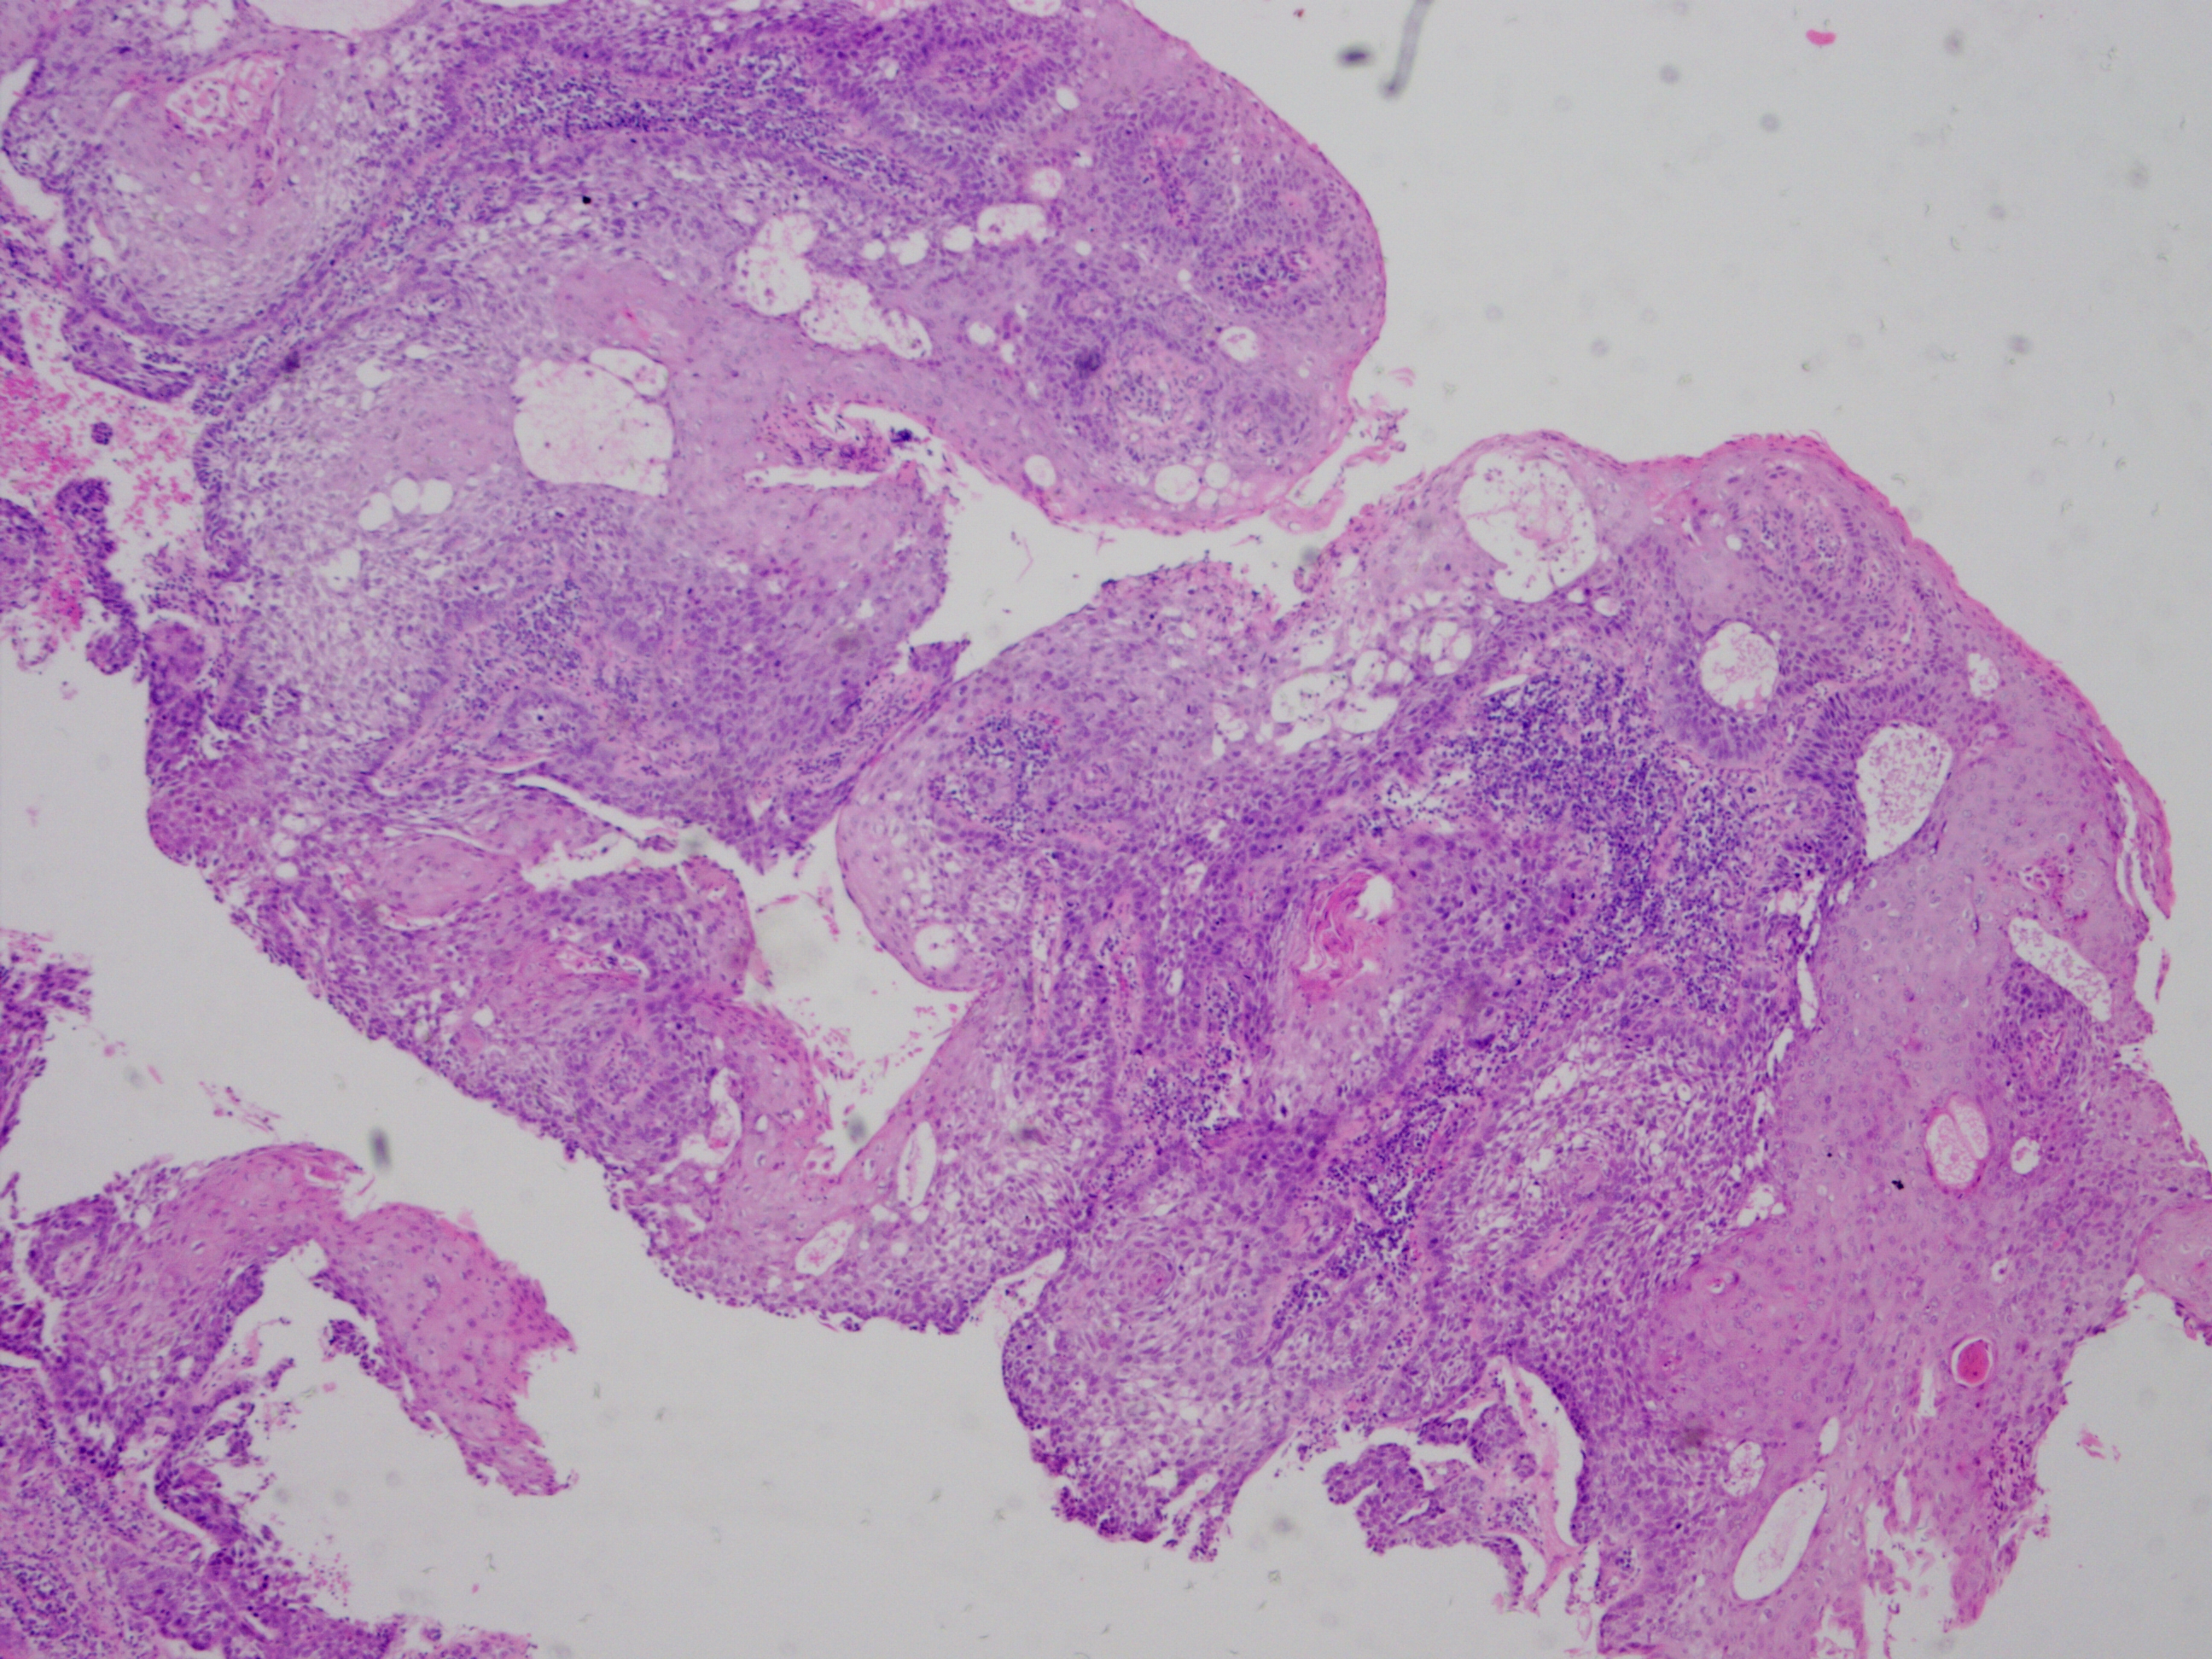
View 1: original magnification x40.
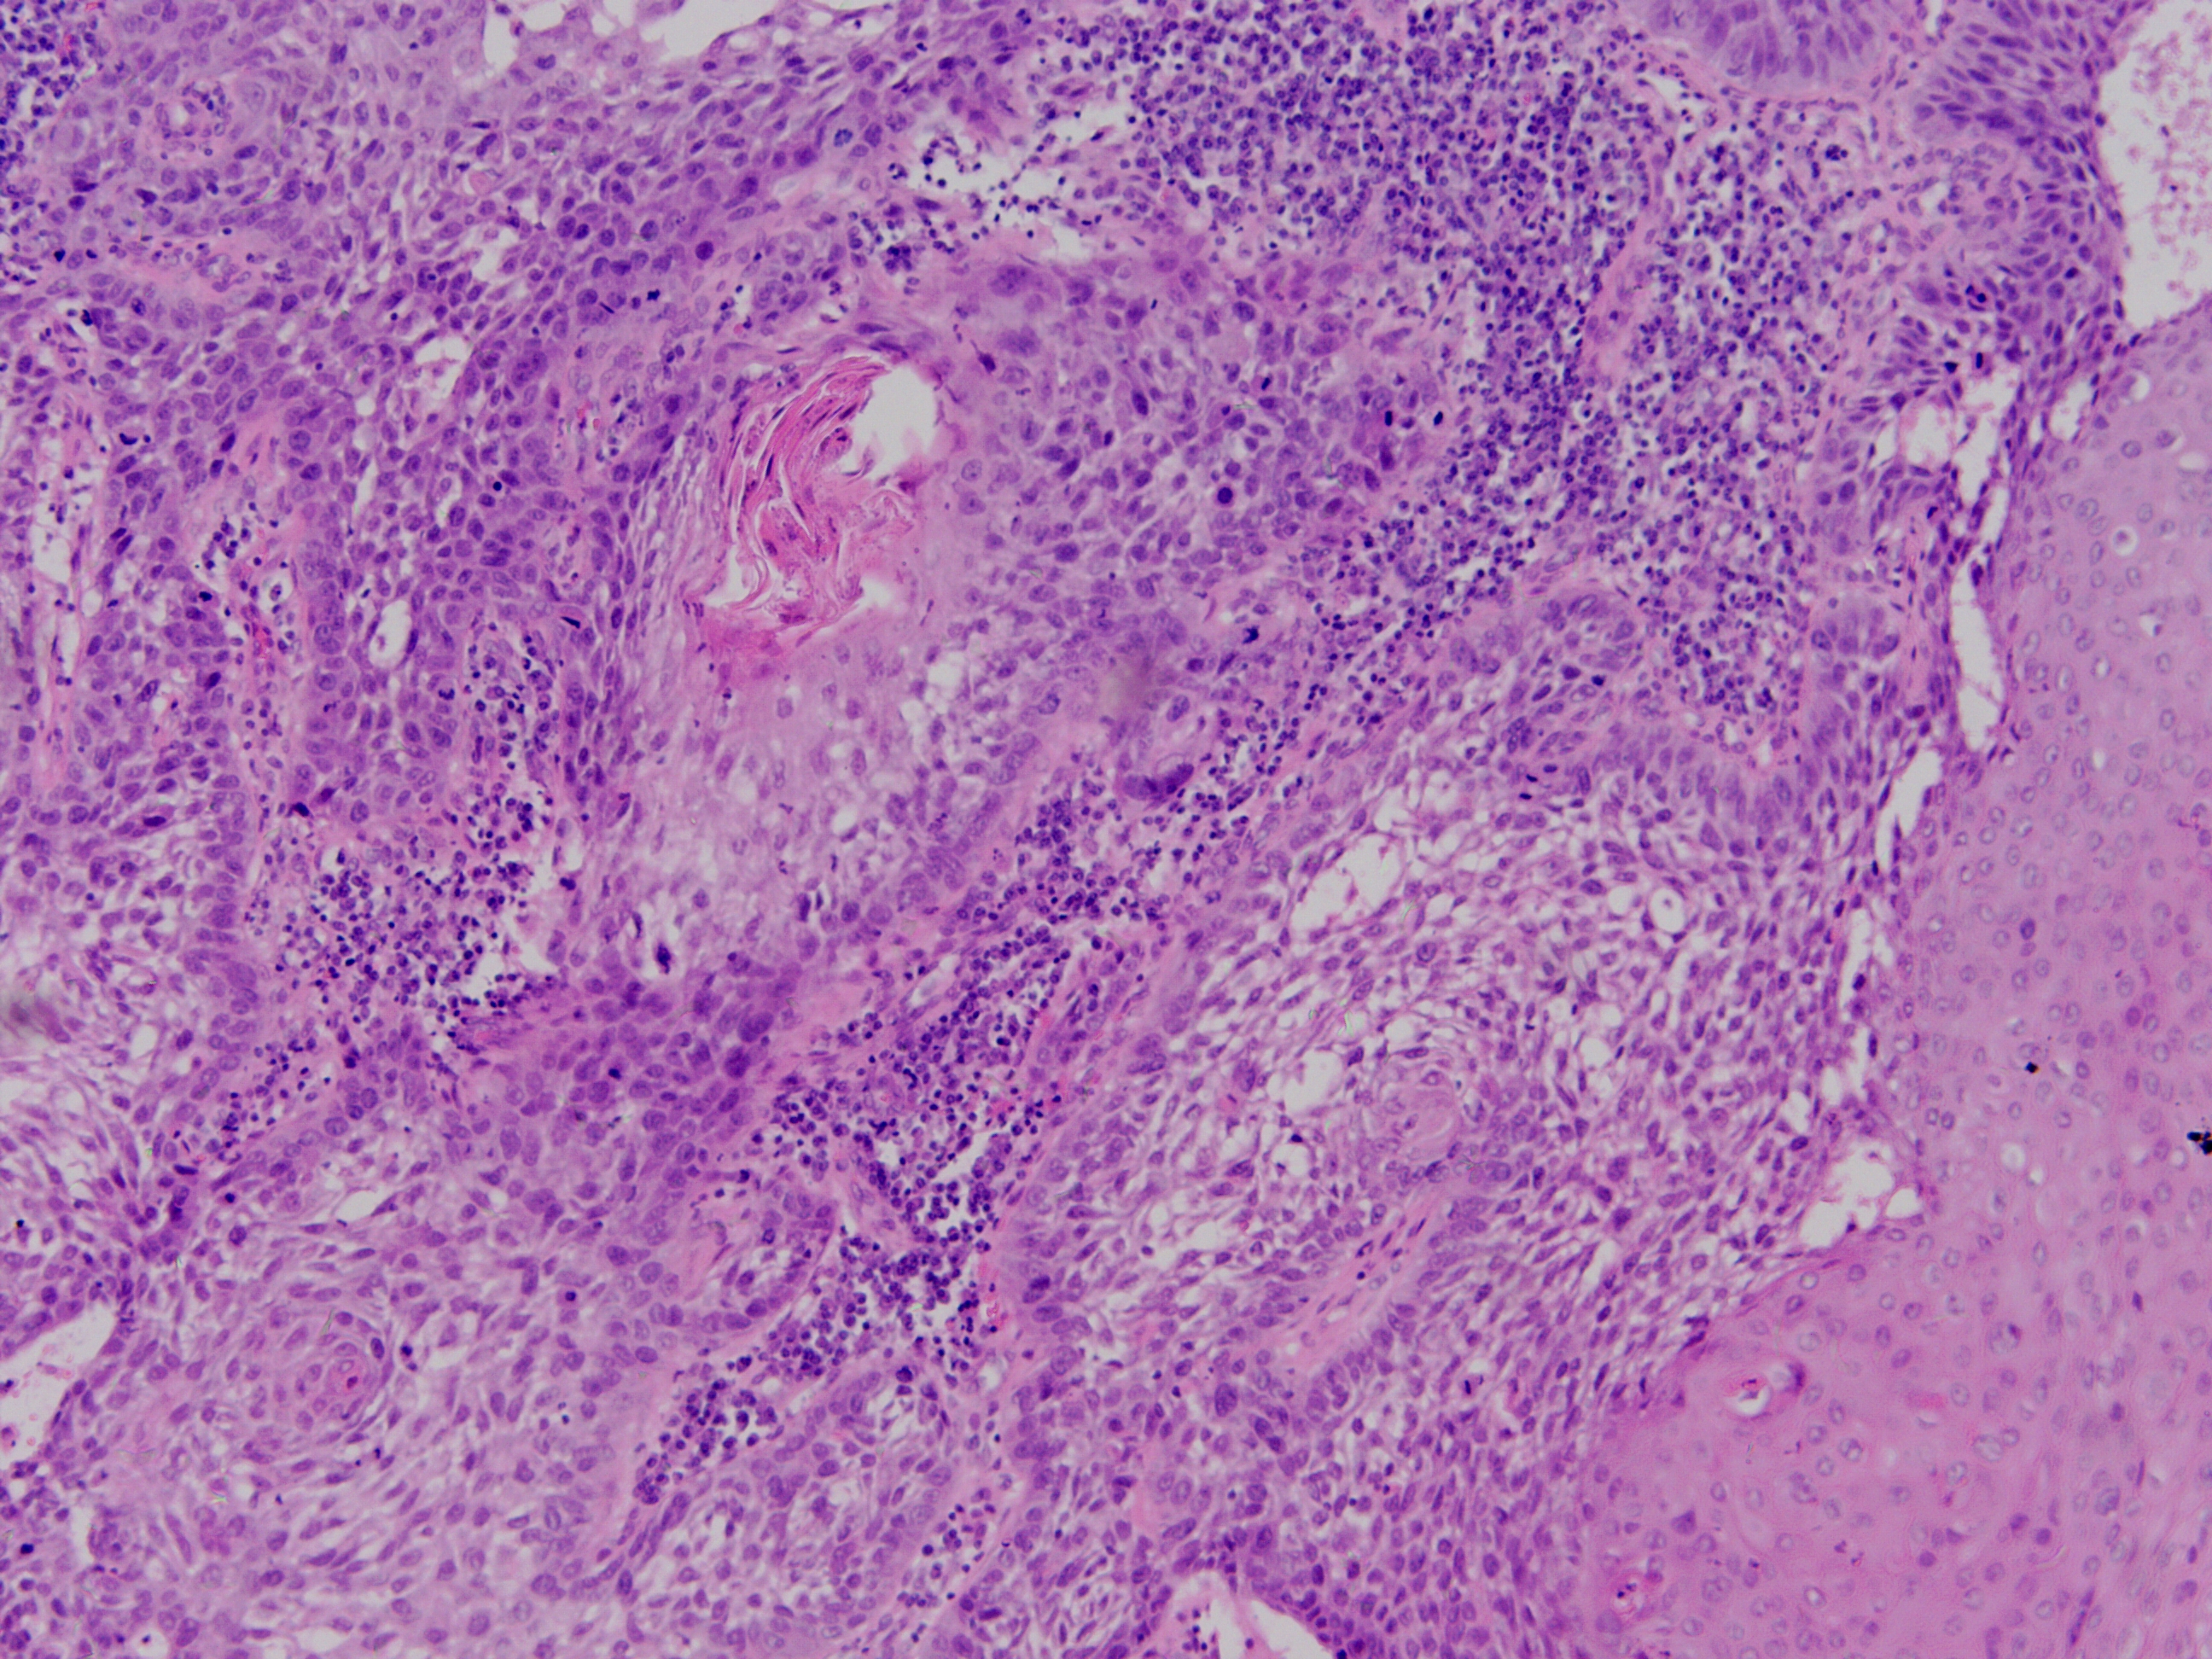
View 2: original magnification x100.
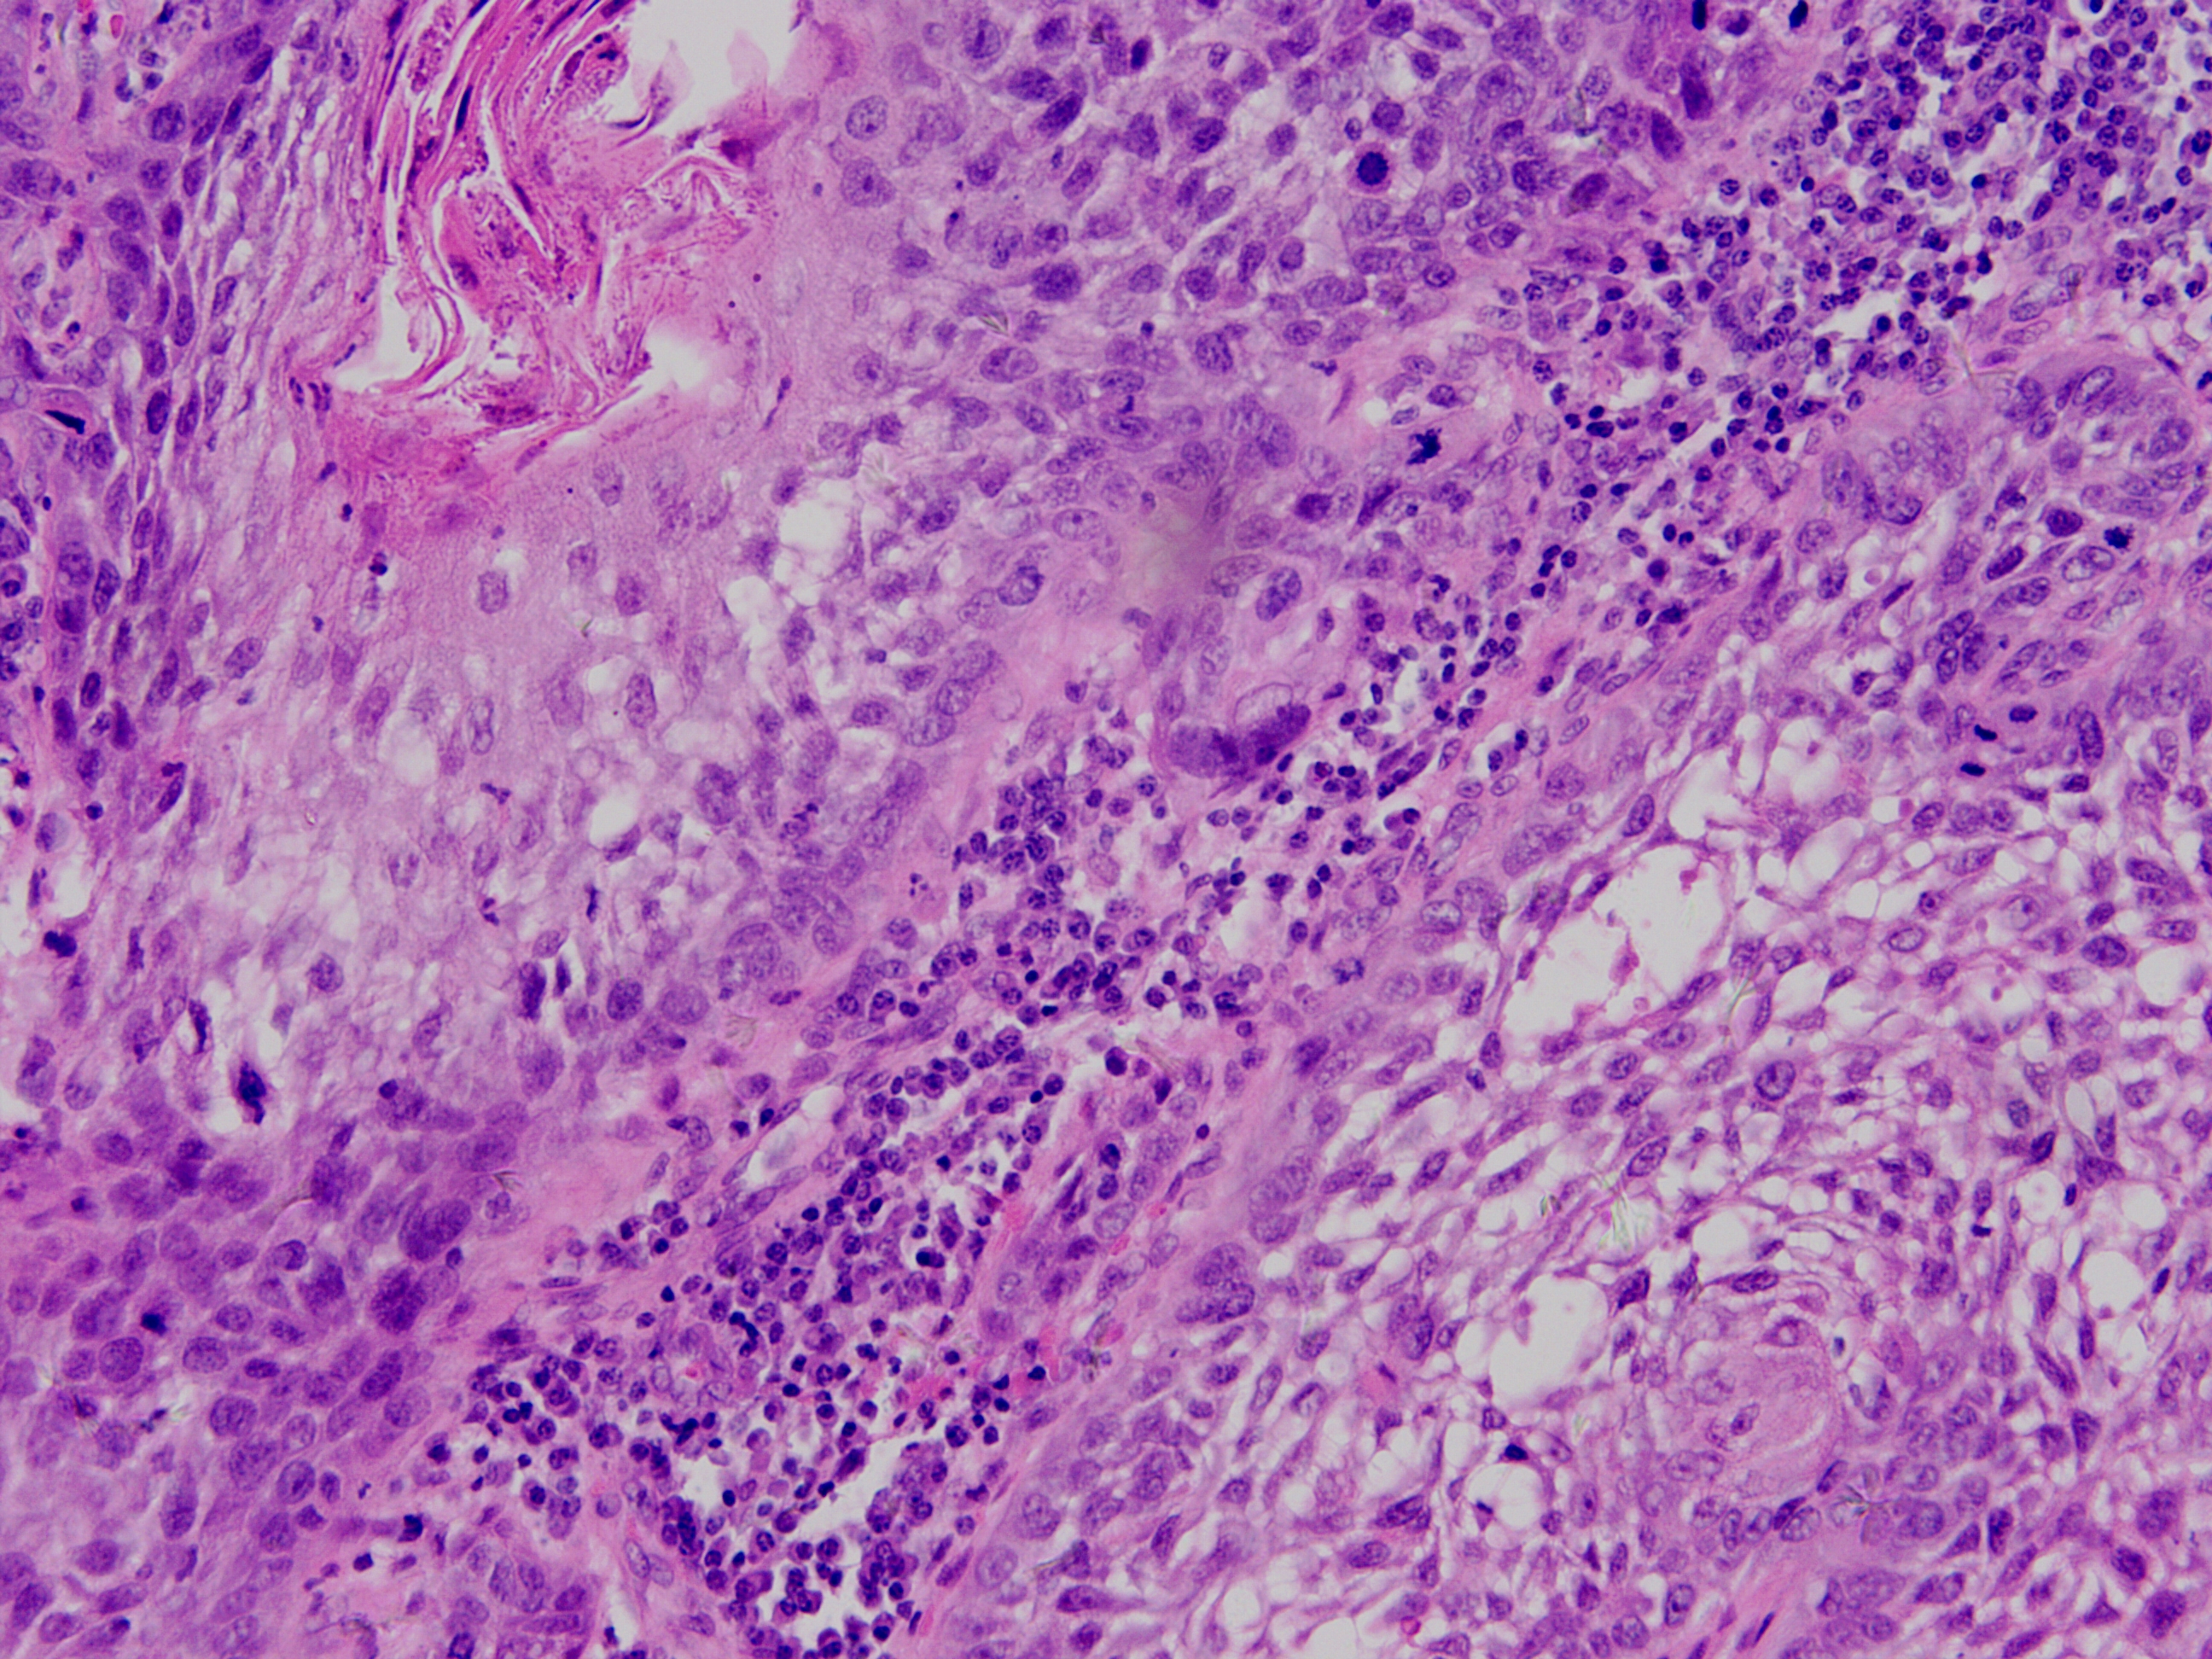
View 3: original magnification x200.
Histology of a lesion of the tongue (H&E). The pathologist photographed the center of the lesion.
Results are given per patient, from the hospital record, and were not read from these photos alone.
{
  "diagnosis": "squamous cell carcinoma",
  "differentiation": "moderately differentiated",
  "recorded_in_chart": {
    "vascular_invasion": false,
    "perineural_invasion": false,
    "lymph_node_metastasis": false,
    "resection_margin": "negative"
  }
}